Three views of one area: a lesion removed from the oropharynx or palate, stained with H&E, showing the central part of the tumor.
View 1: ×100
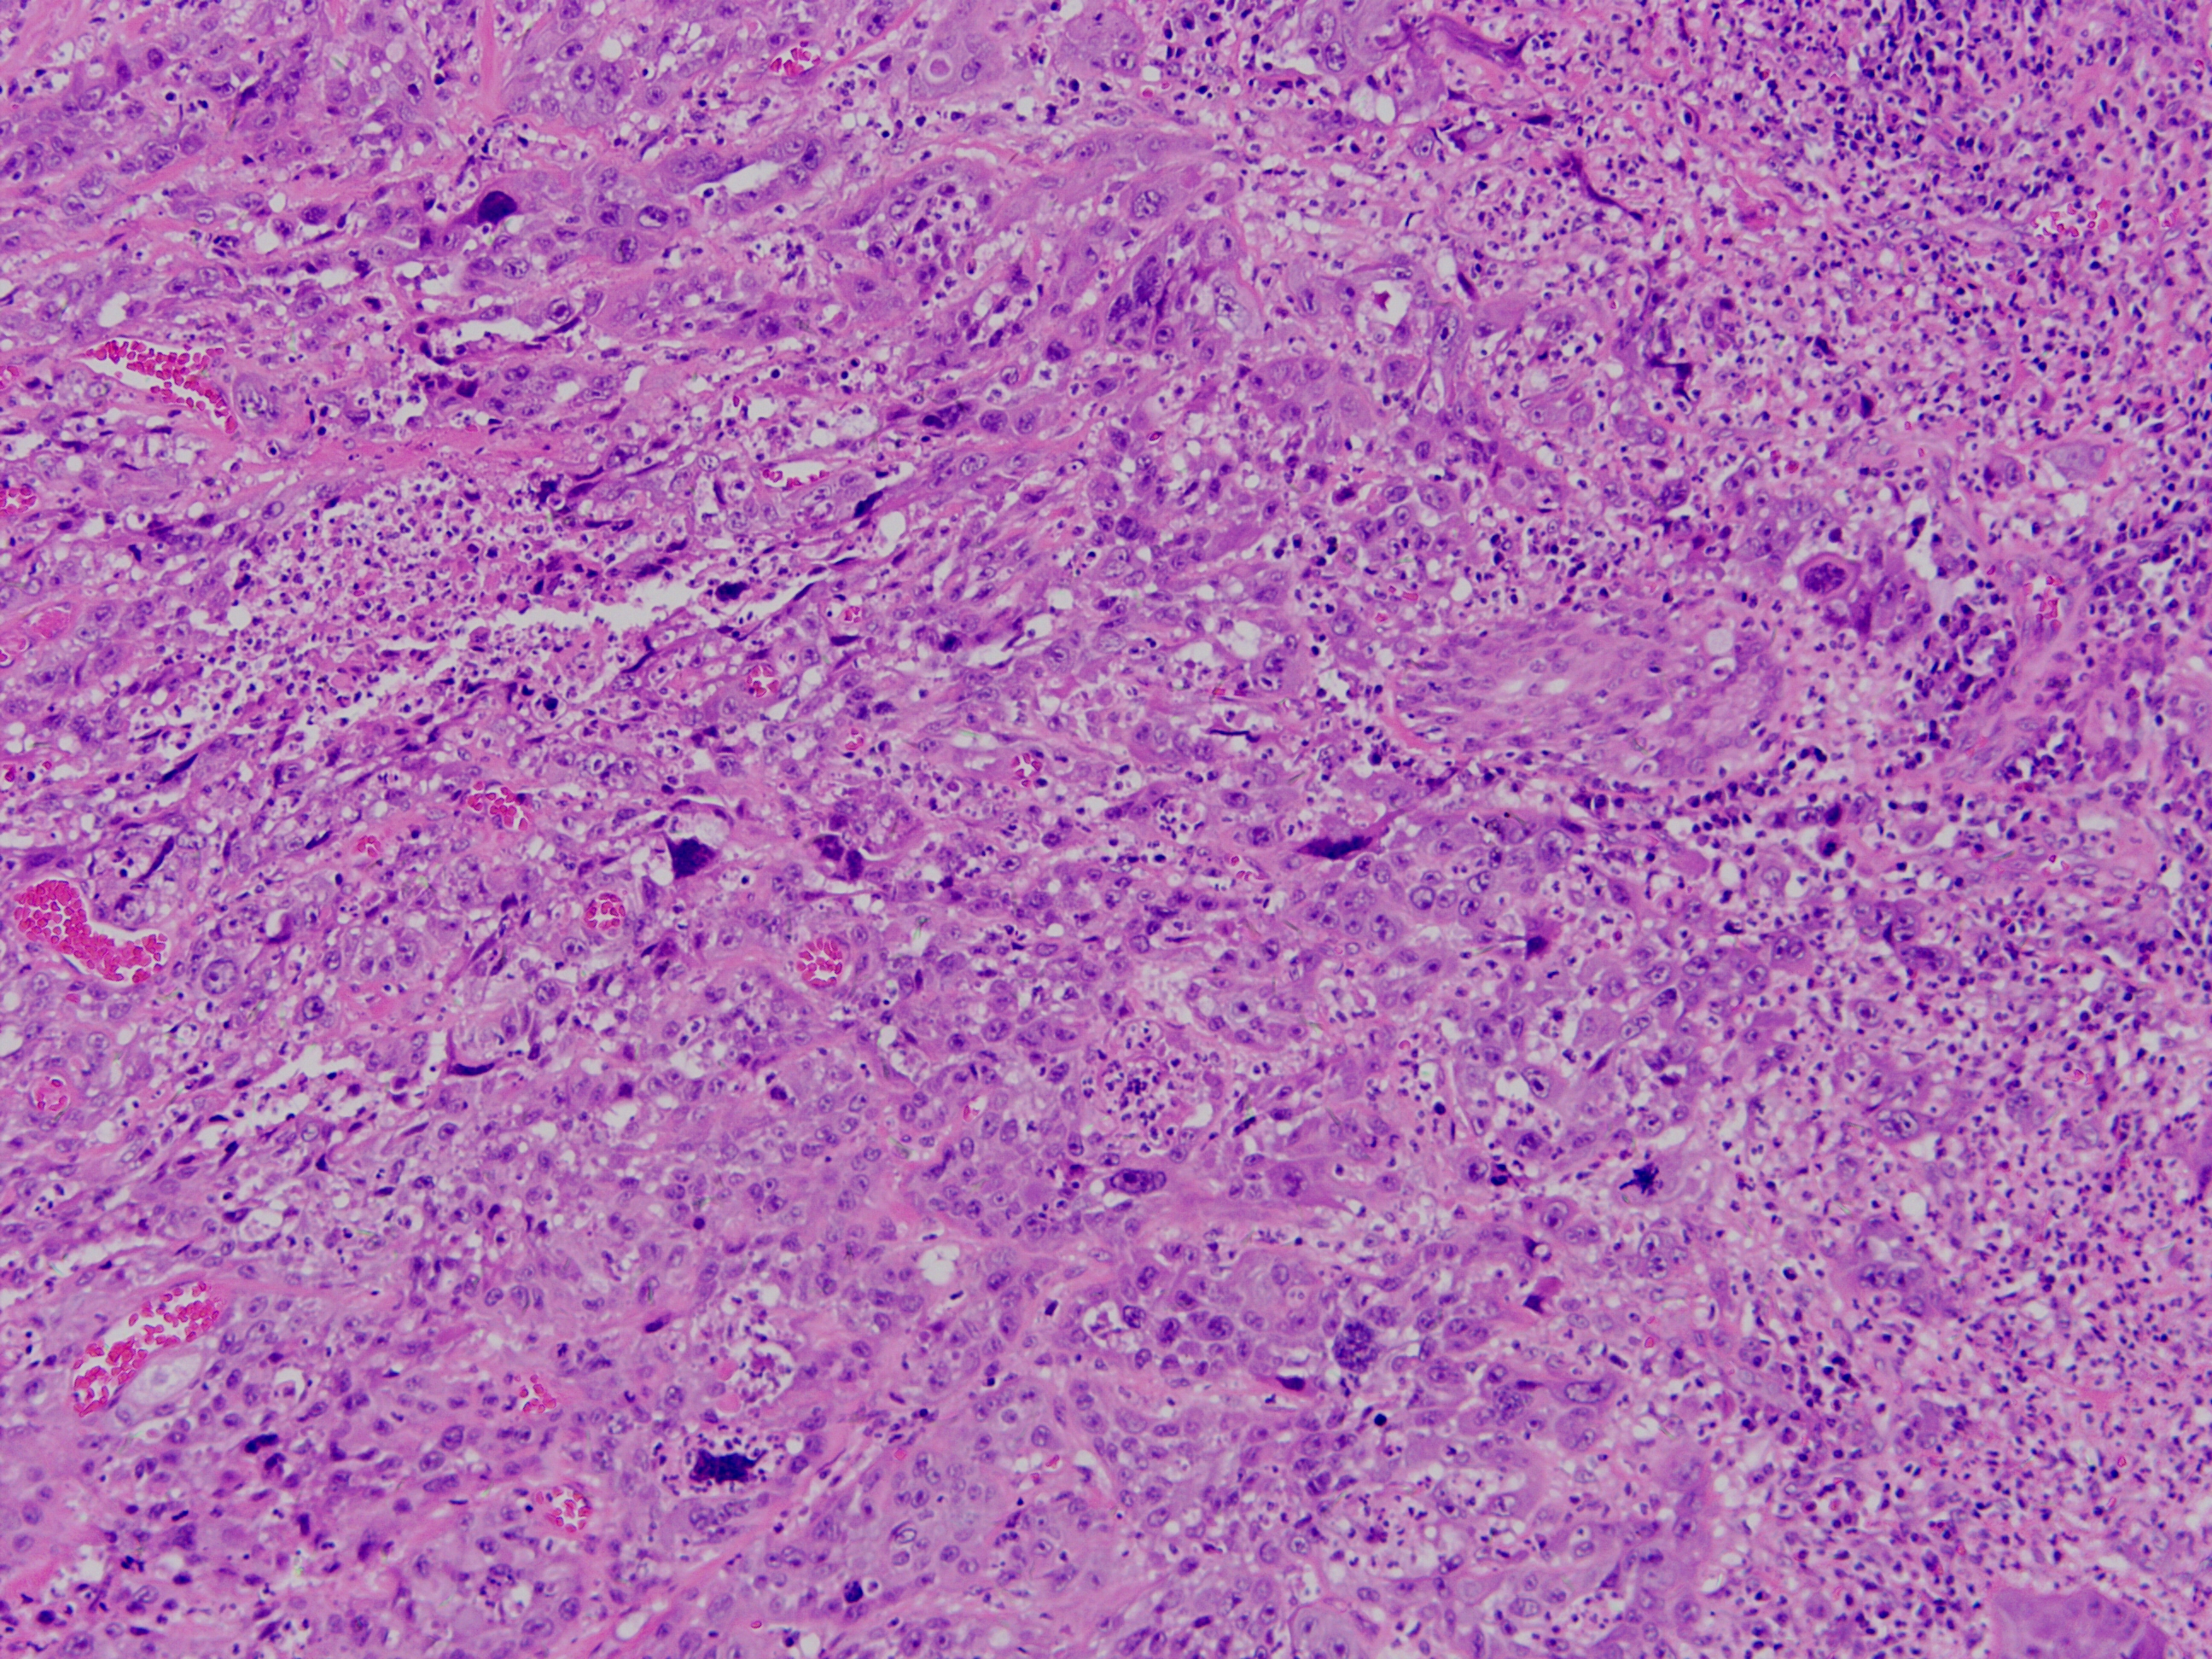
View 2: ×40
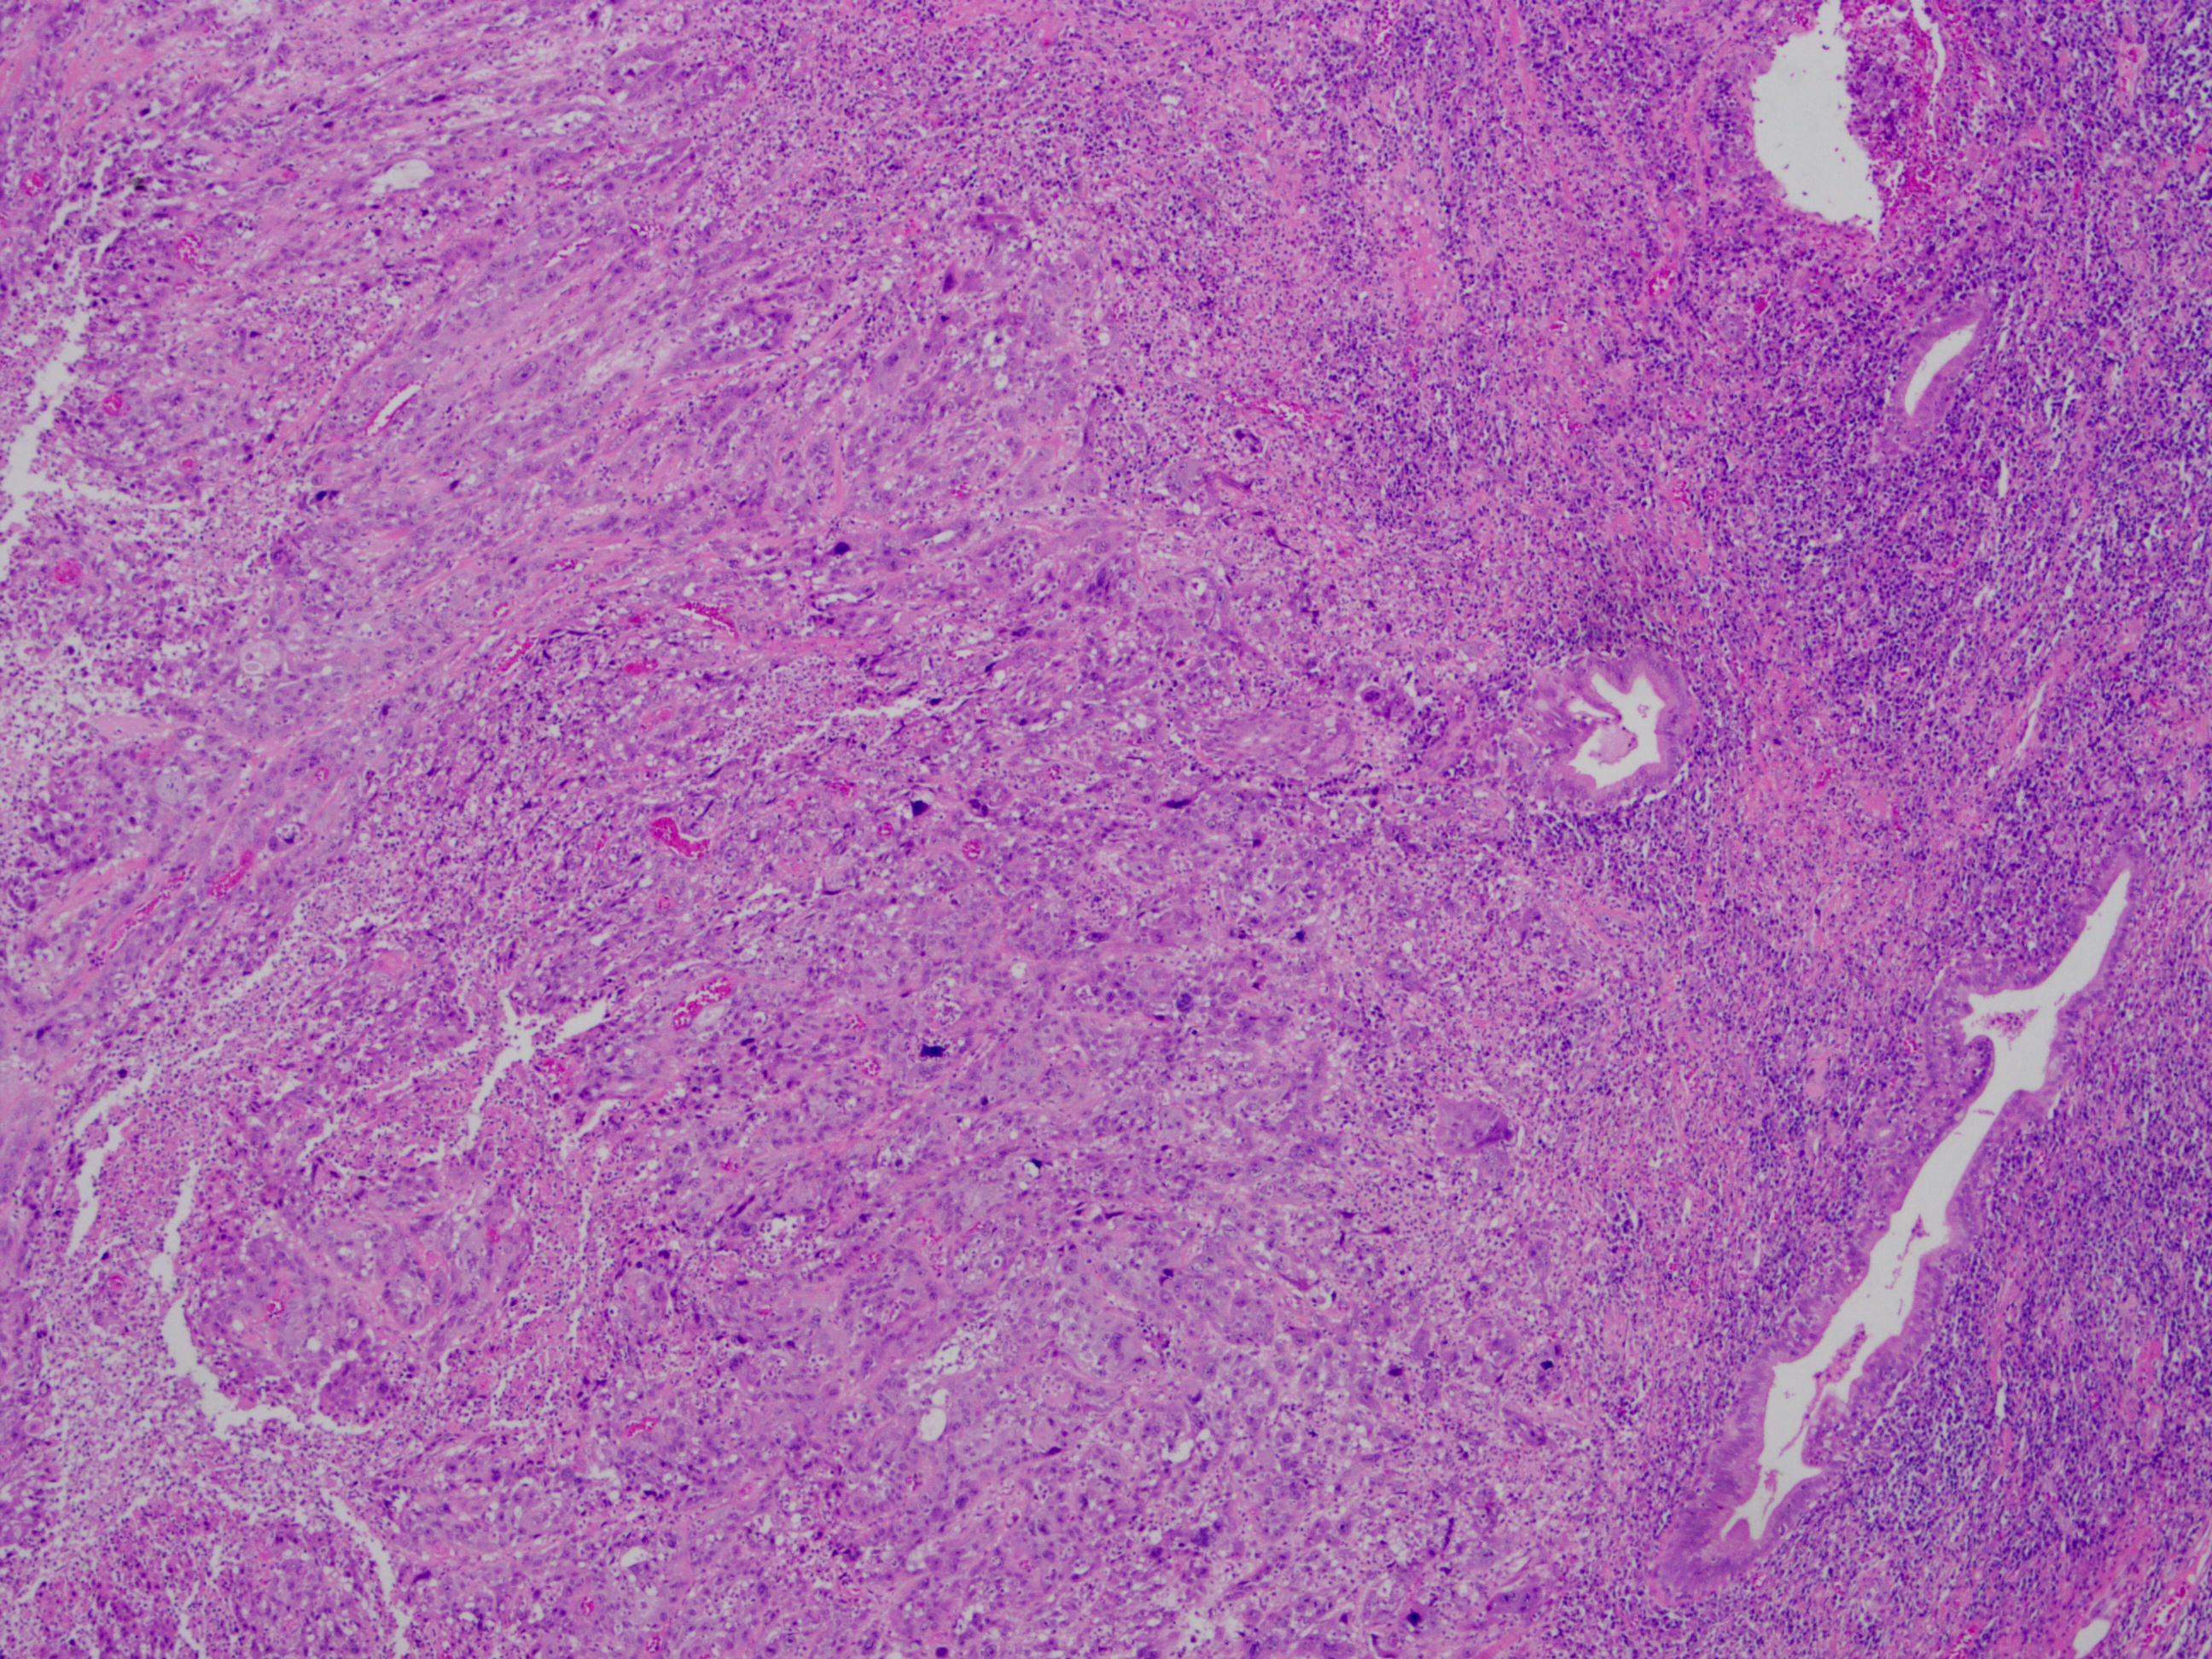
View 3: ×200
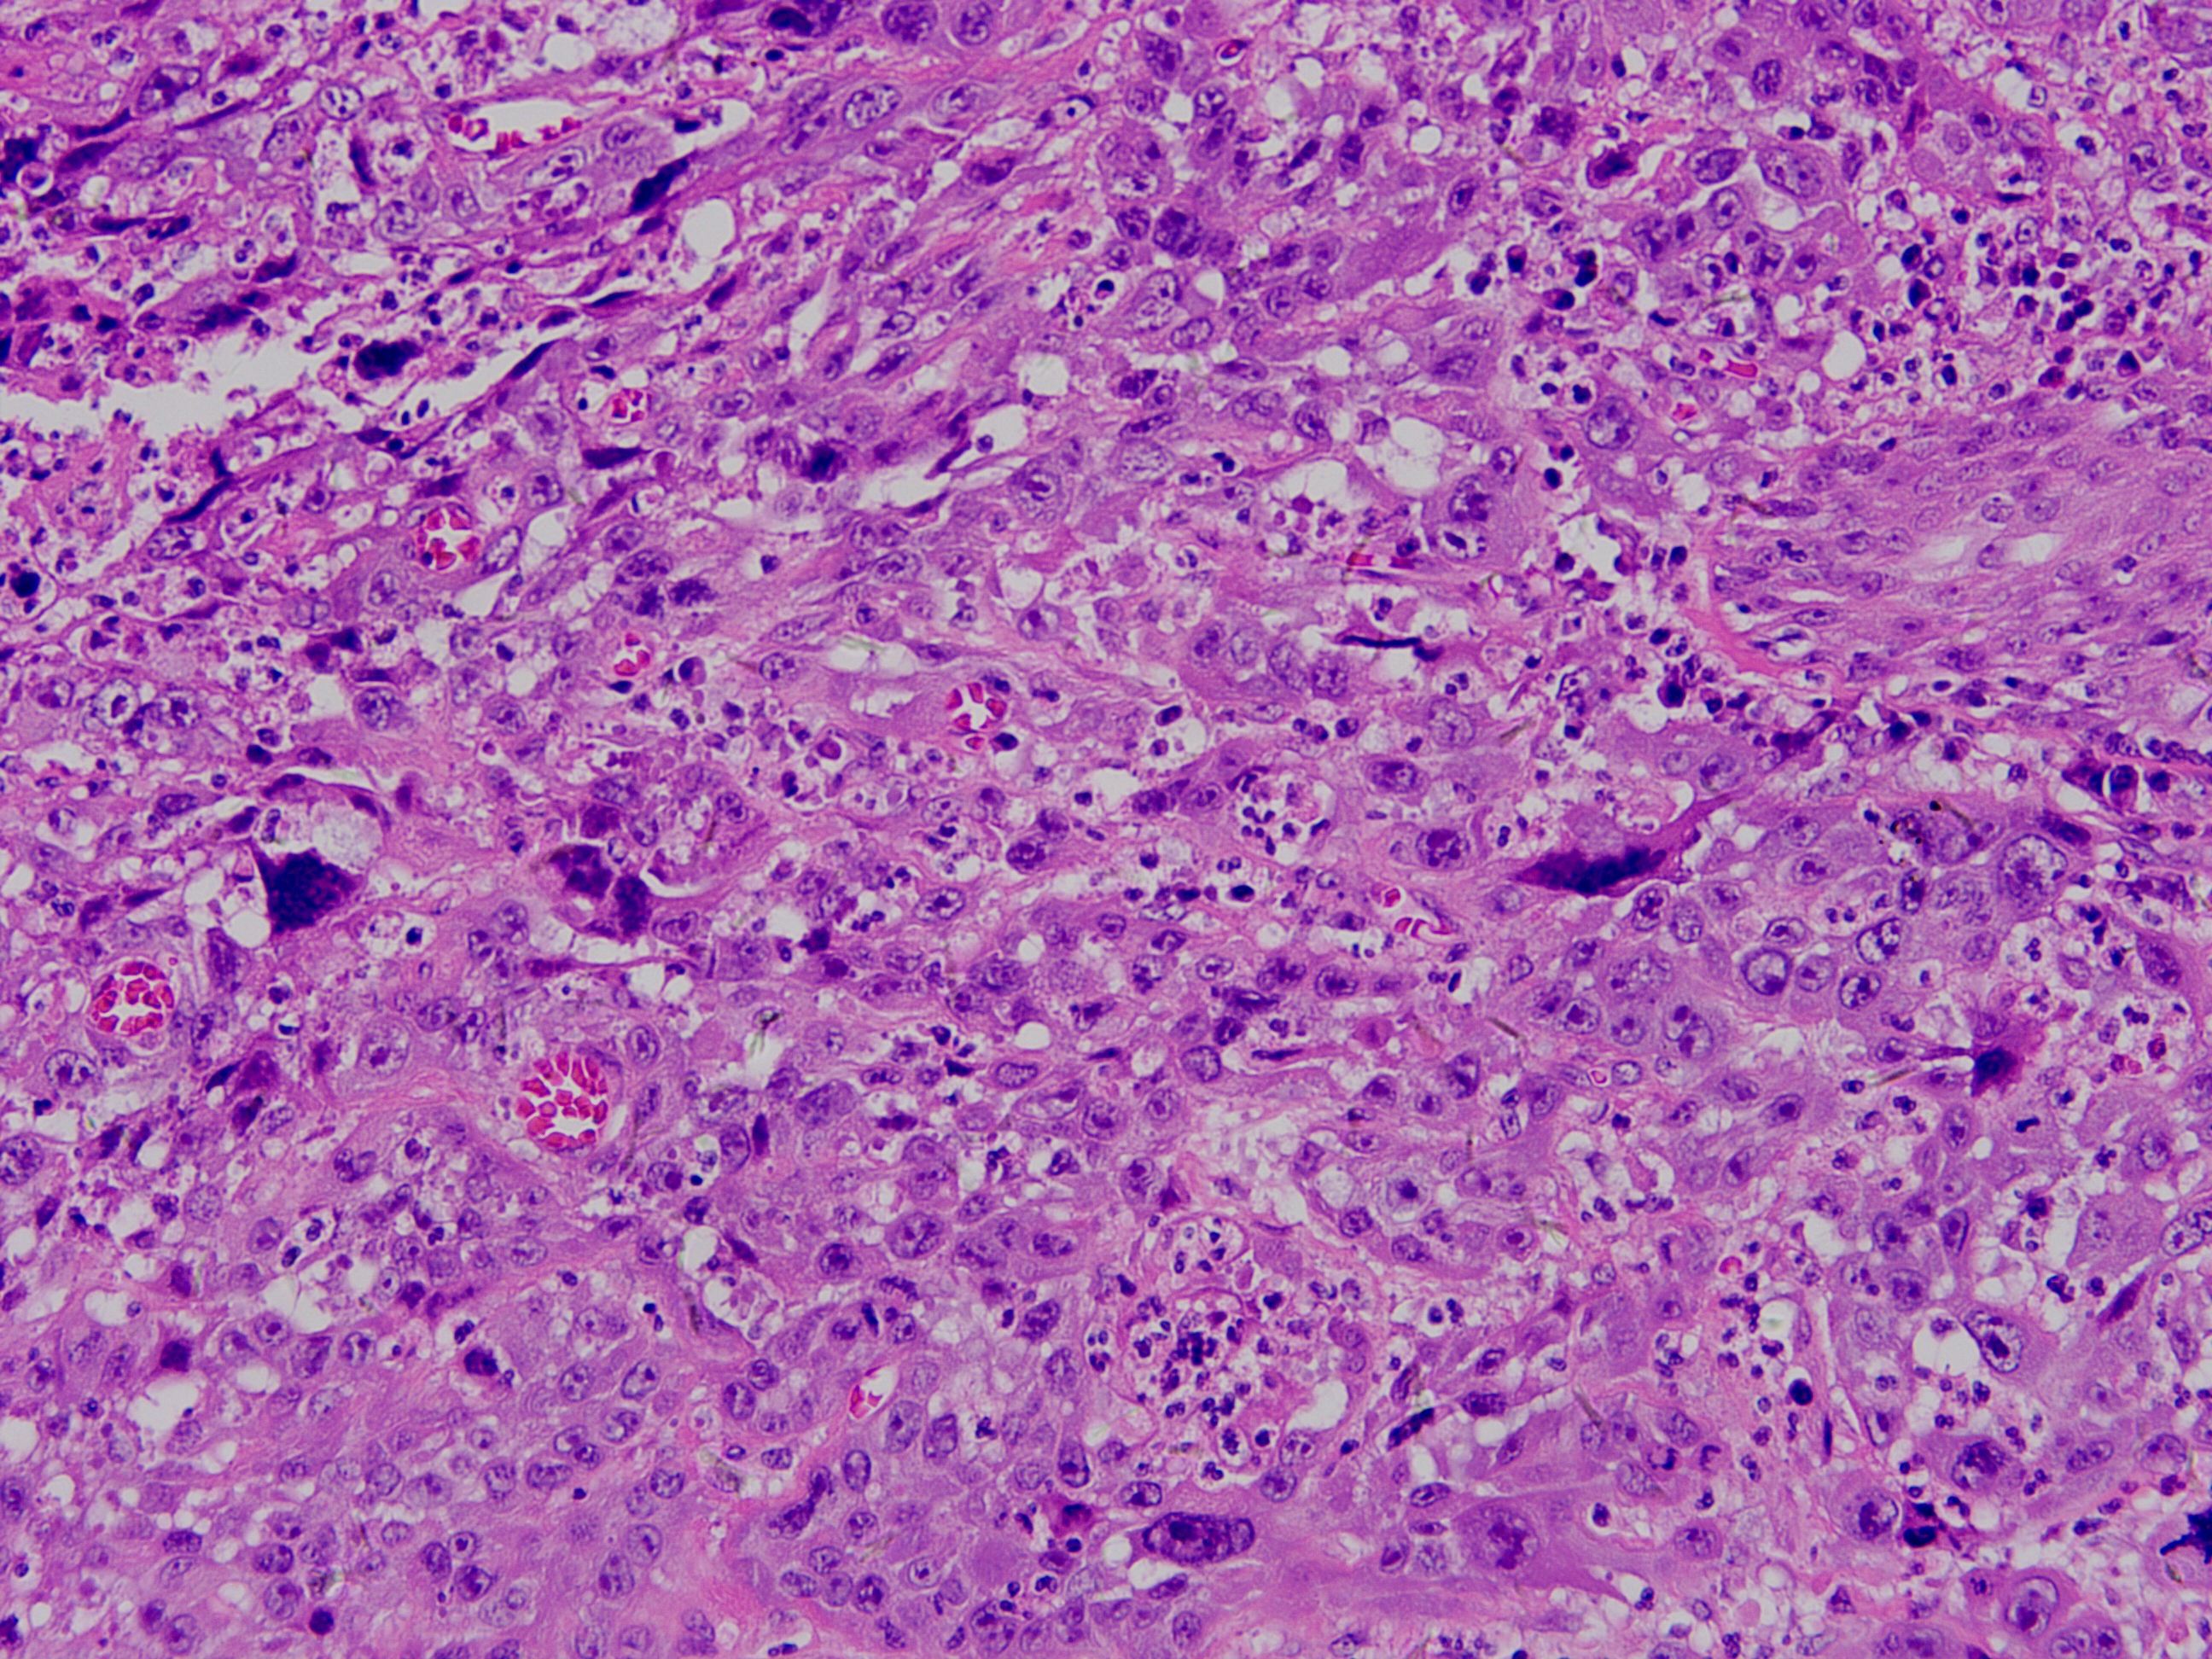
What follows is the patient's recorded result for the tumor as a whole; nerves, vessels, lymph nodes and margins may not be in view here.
The recorded diagnosis is squamous cell carcinoma (SCC), poorly differentiated. Recorded findings include intravascular tumor emboli. The record shows no perineural invasion or metastasis to head and neck lymph nodes. The surgical margin was recorded as clear of tumor.